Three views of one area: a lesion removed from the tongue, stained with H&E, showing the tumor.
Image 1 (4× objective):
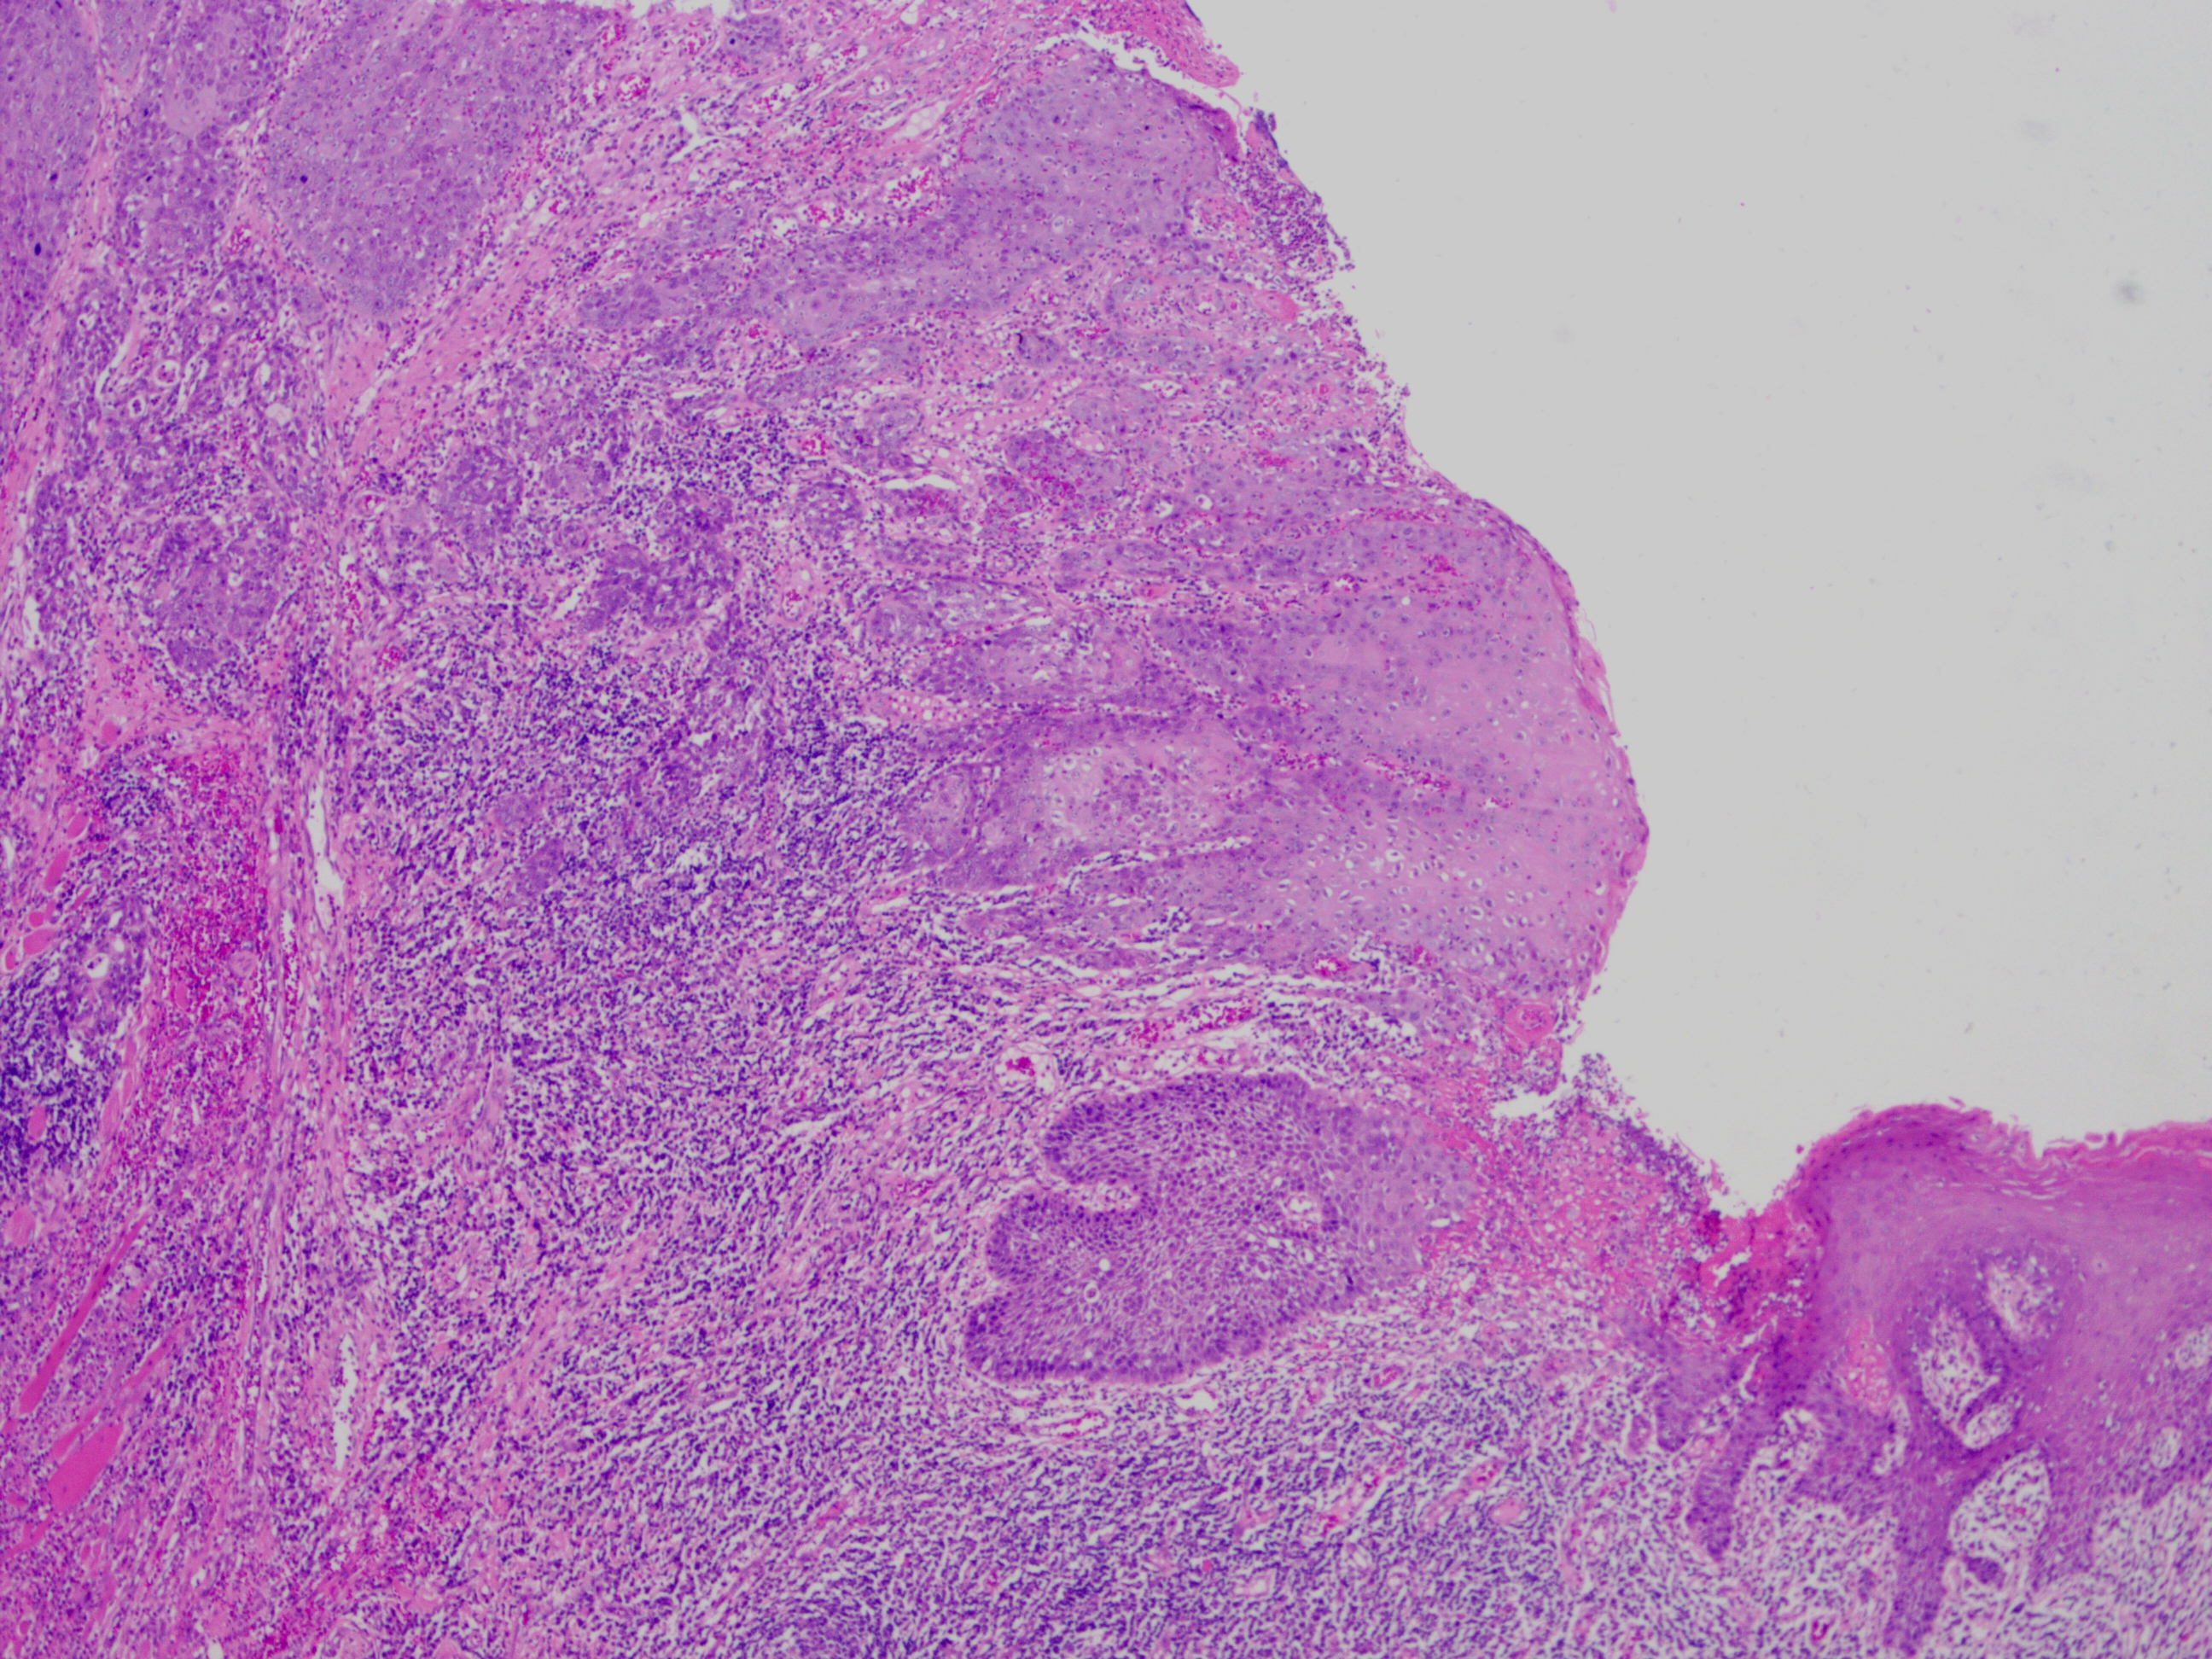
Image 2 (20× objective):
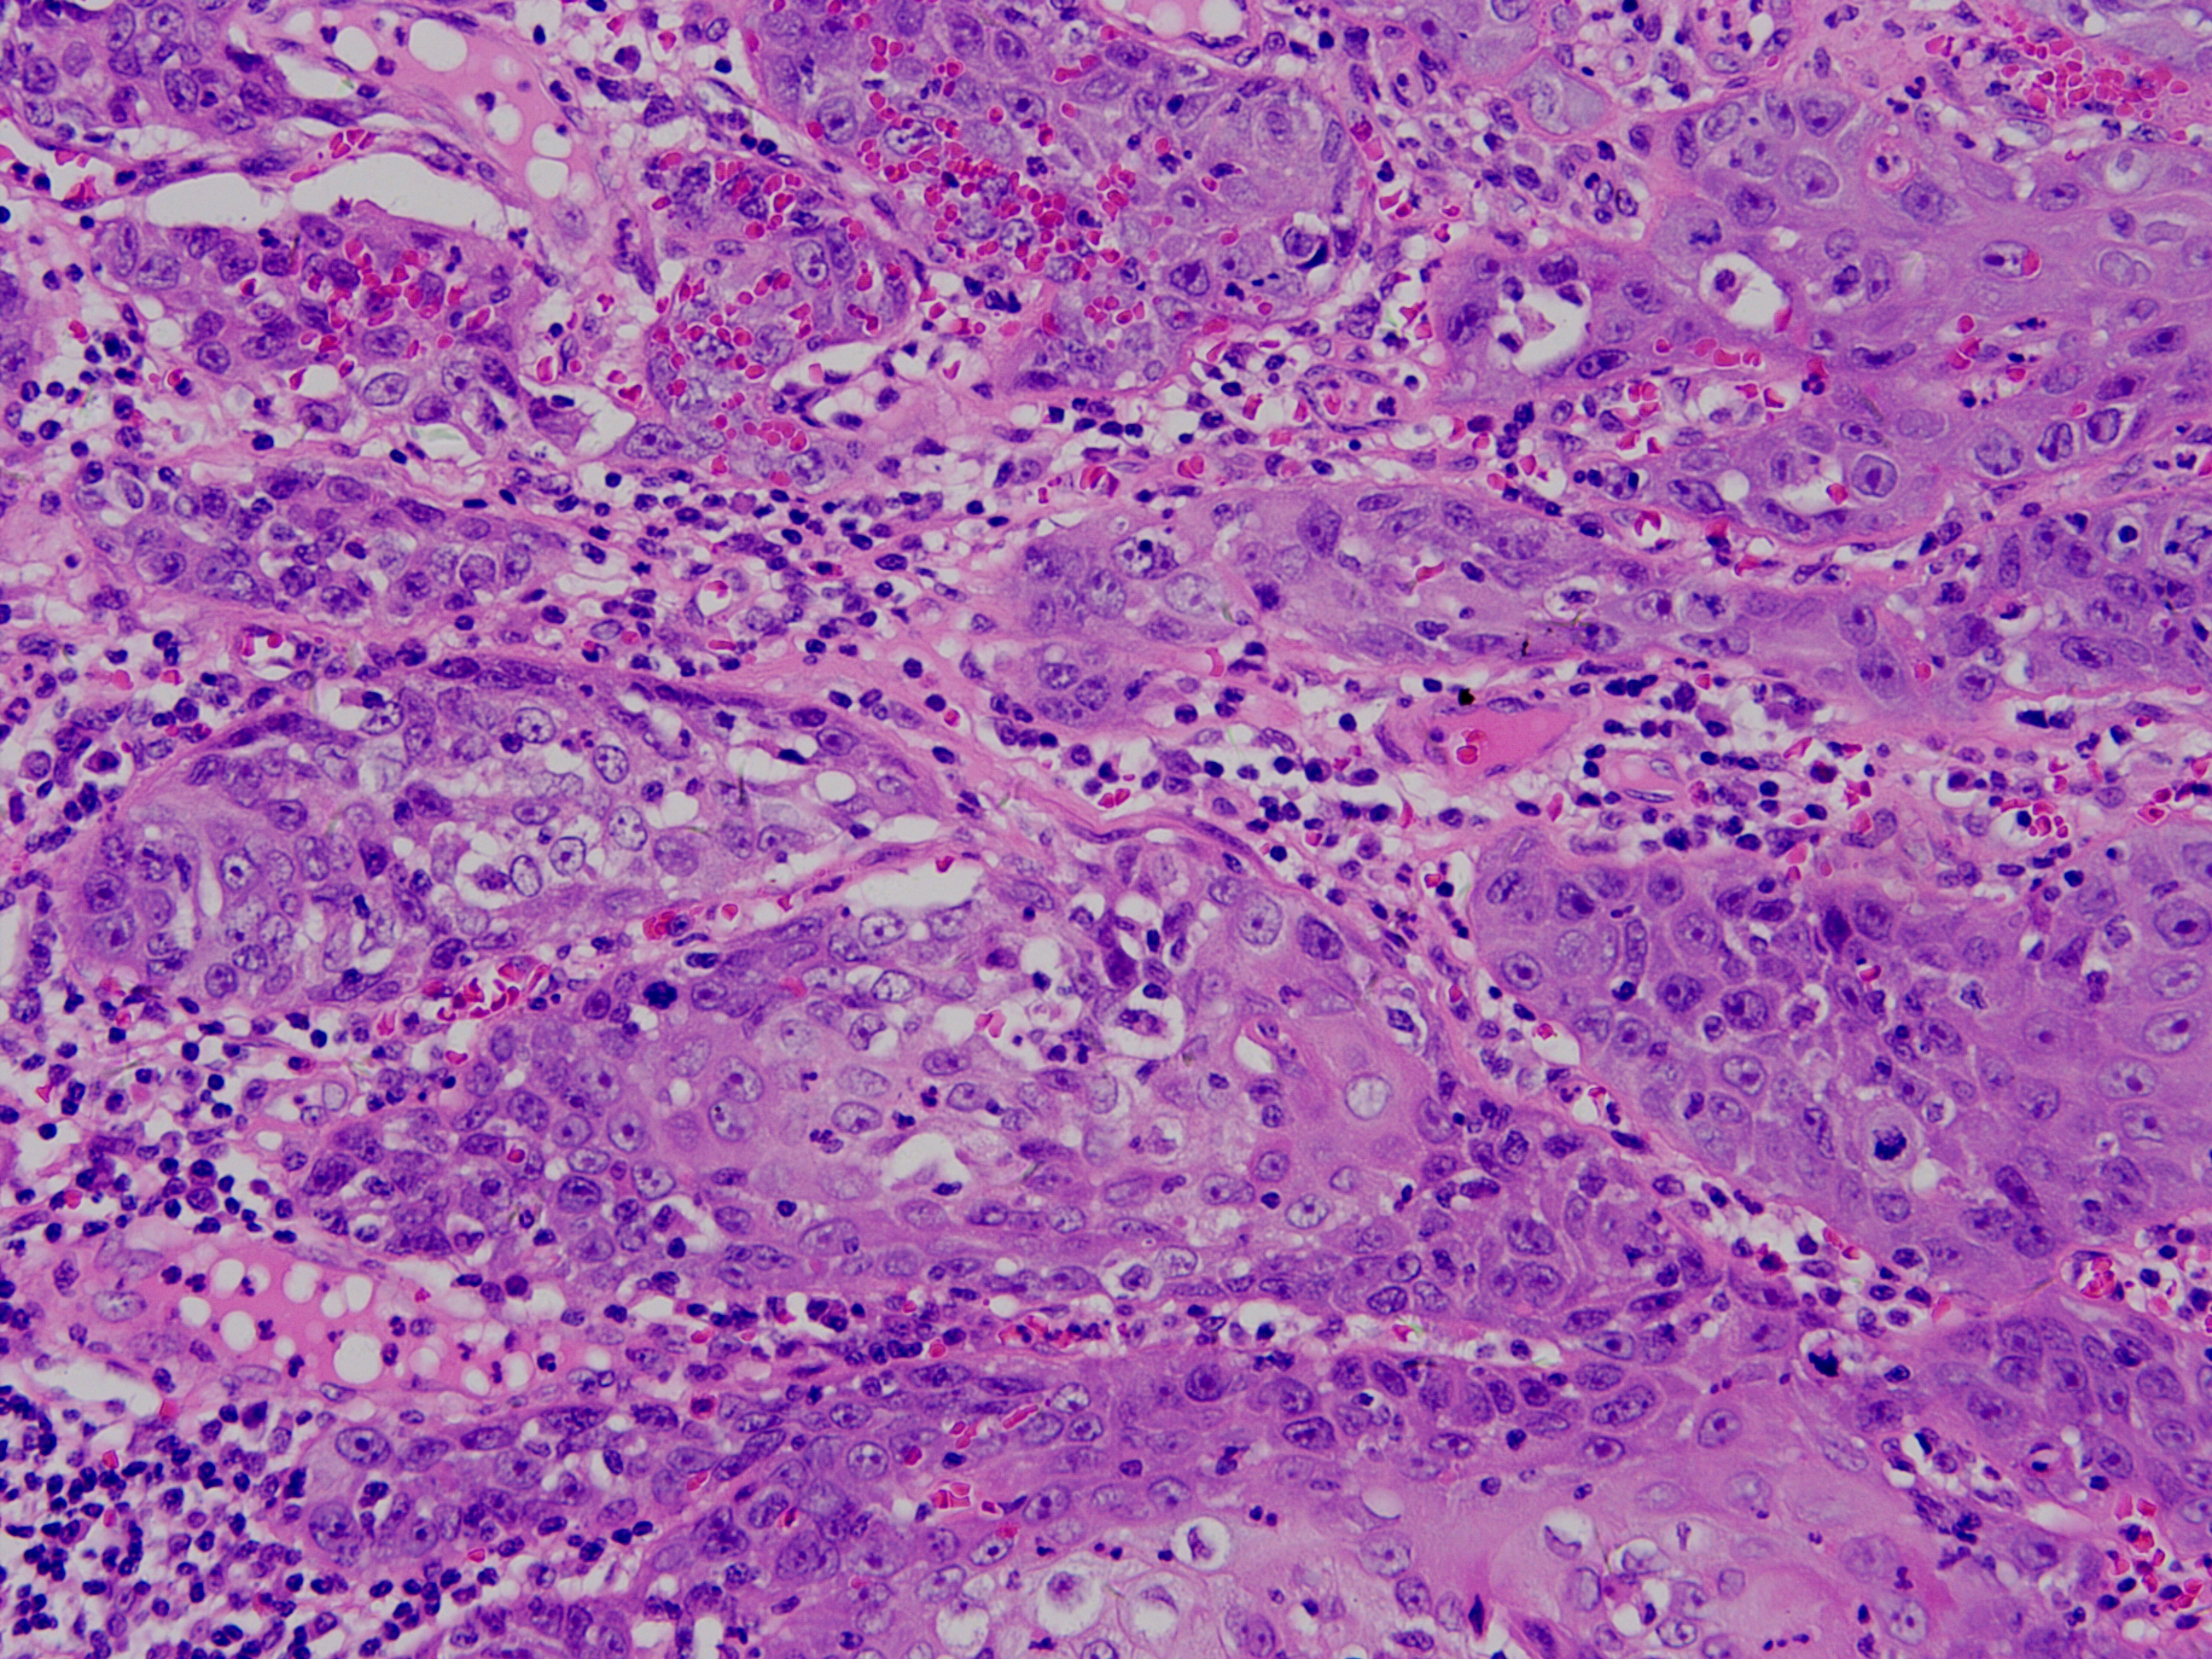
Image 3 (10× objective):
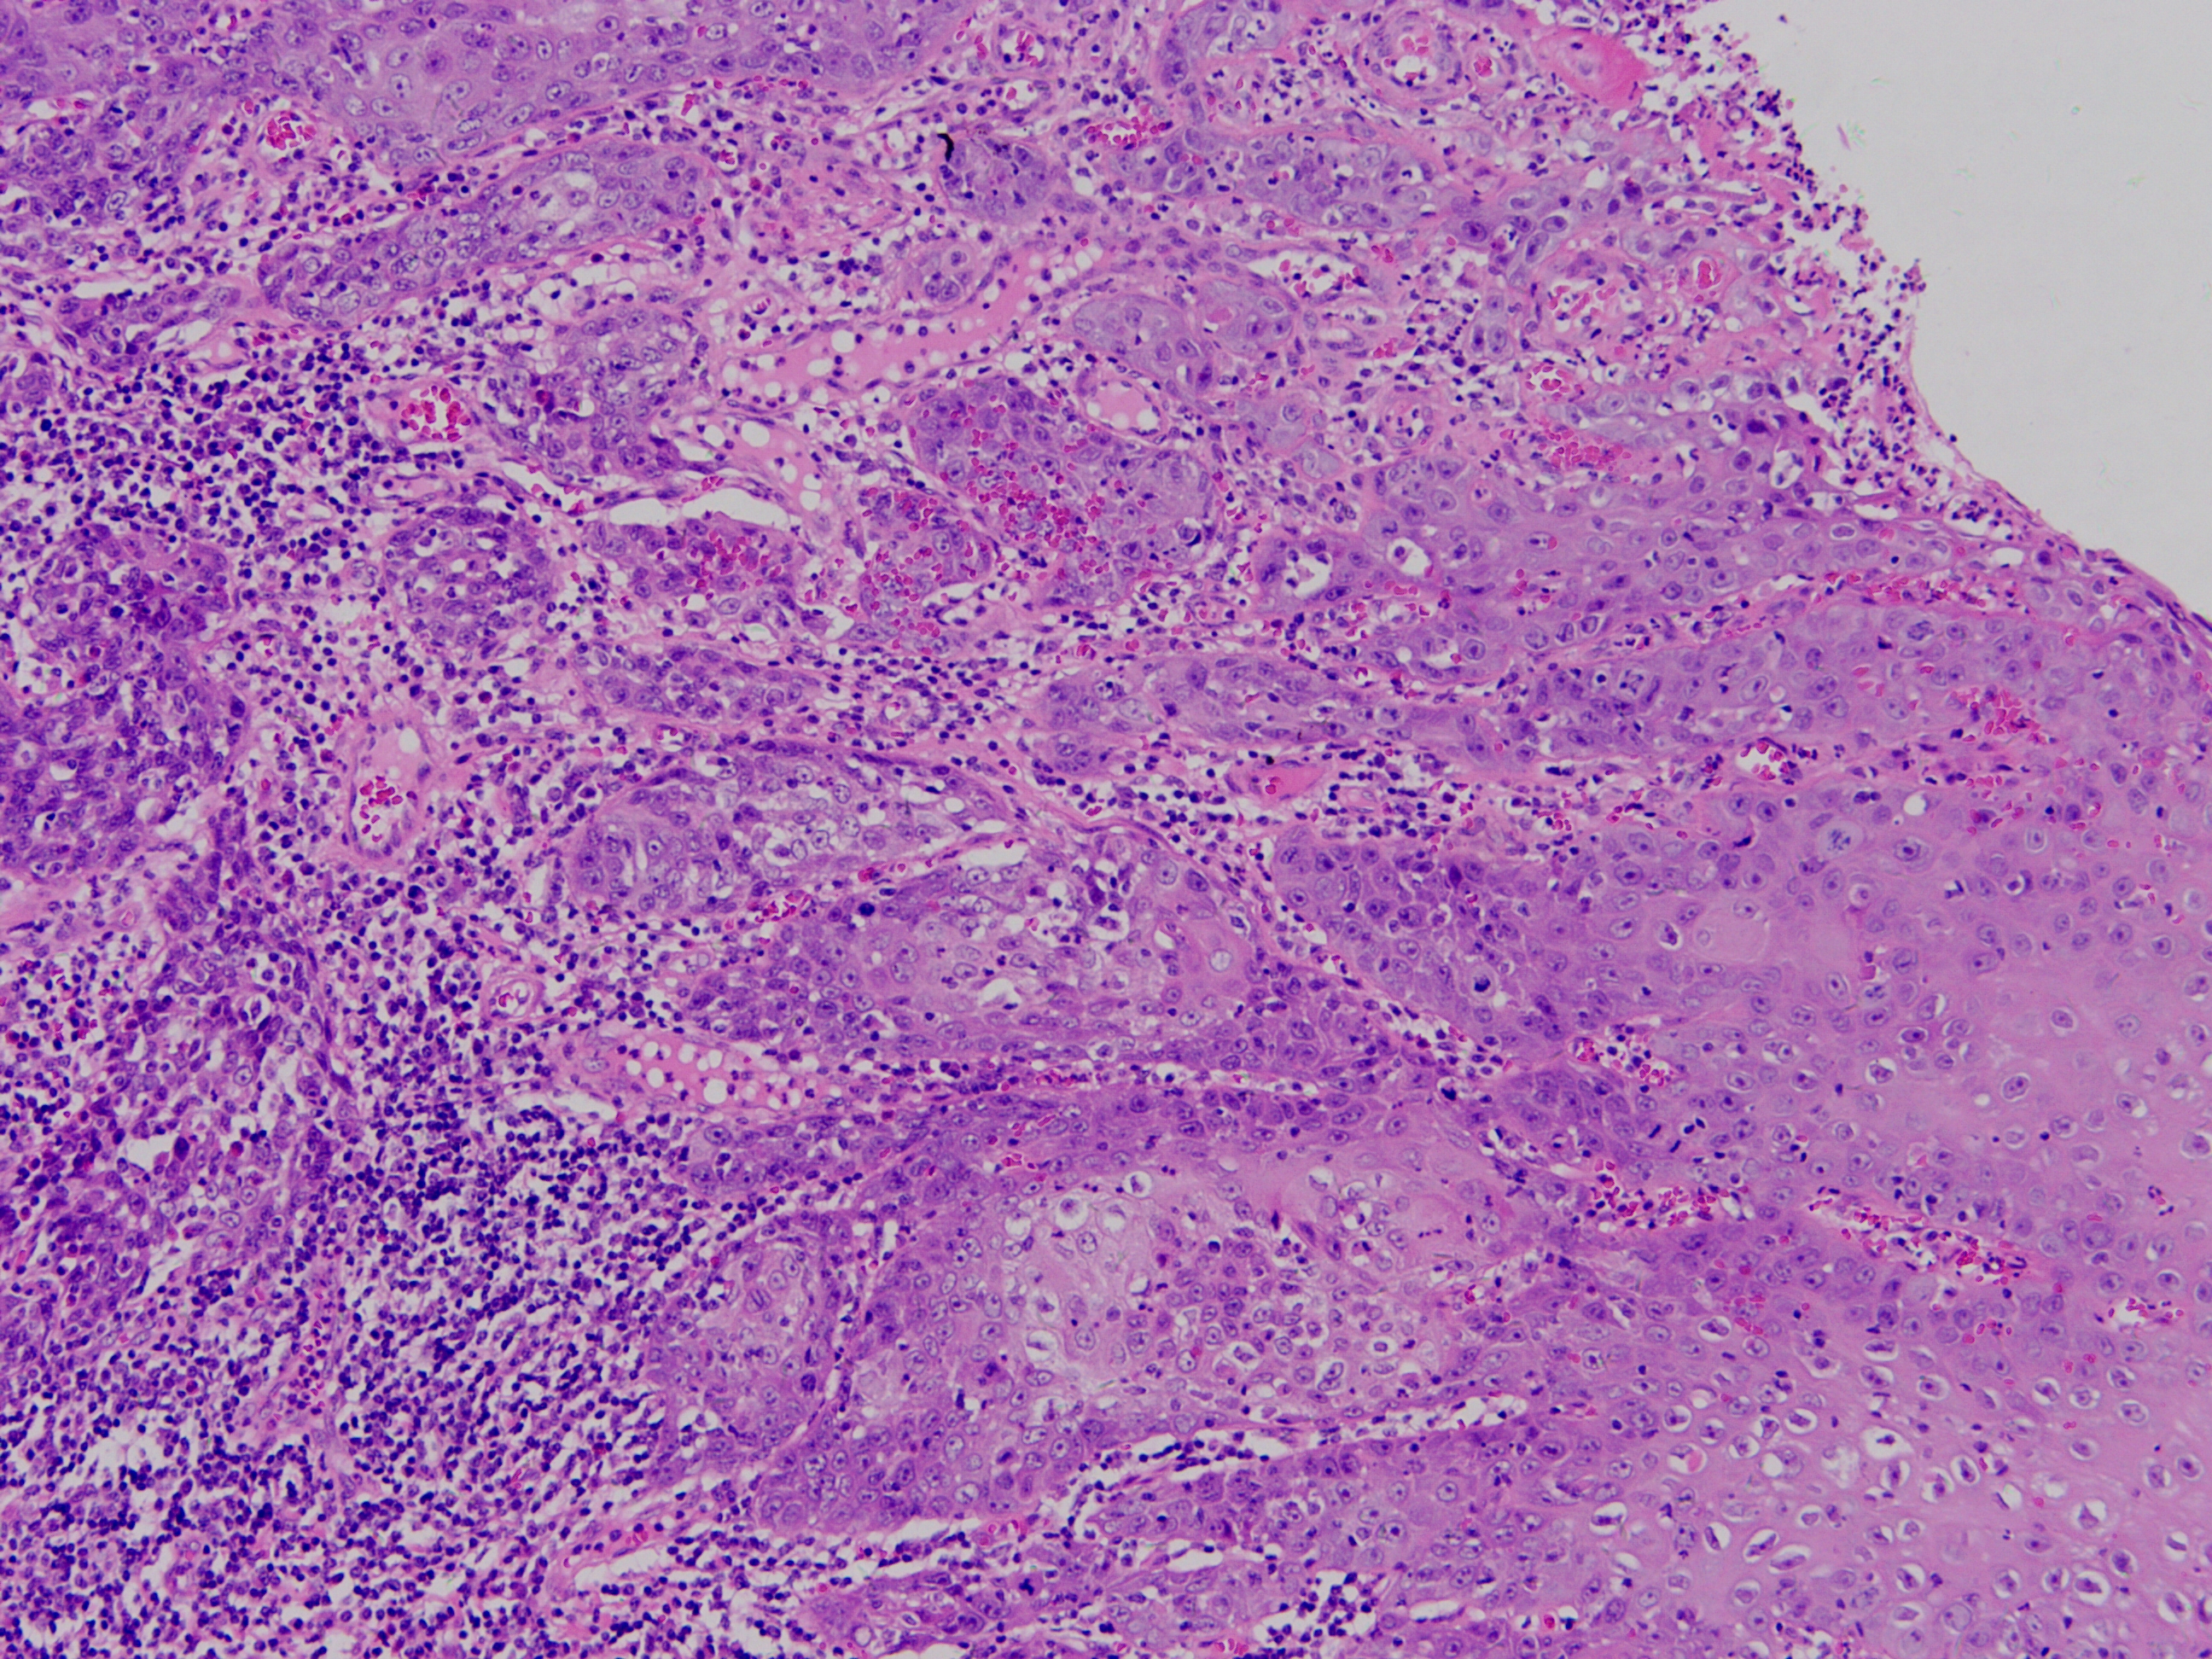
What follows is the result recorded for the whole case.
The tumor was diagnosed as squamous cell carcinoma, moderately differentiated.